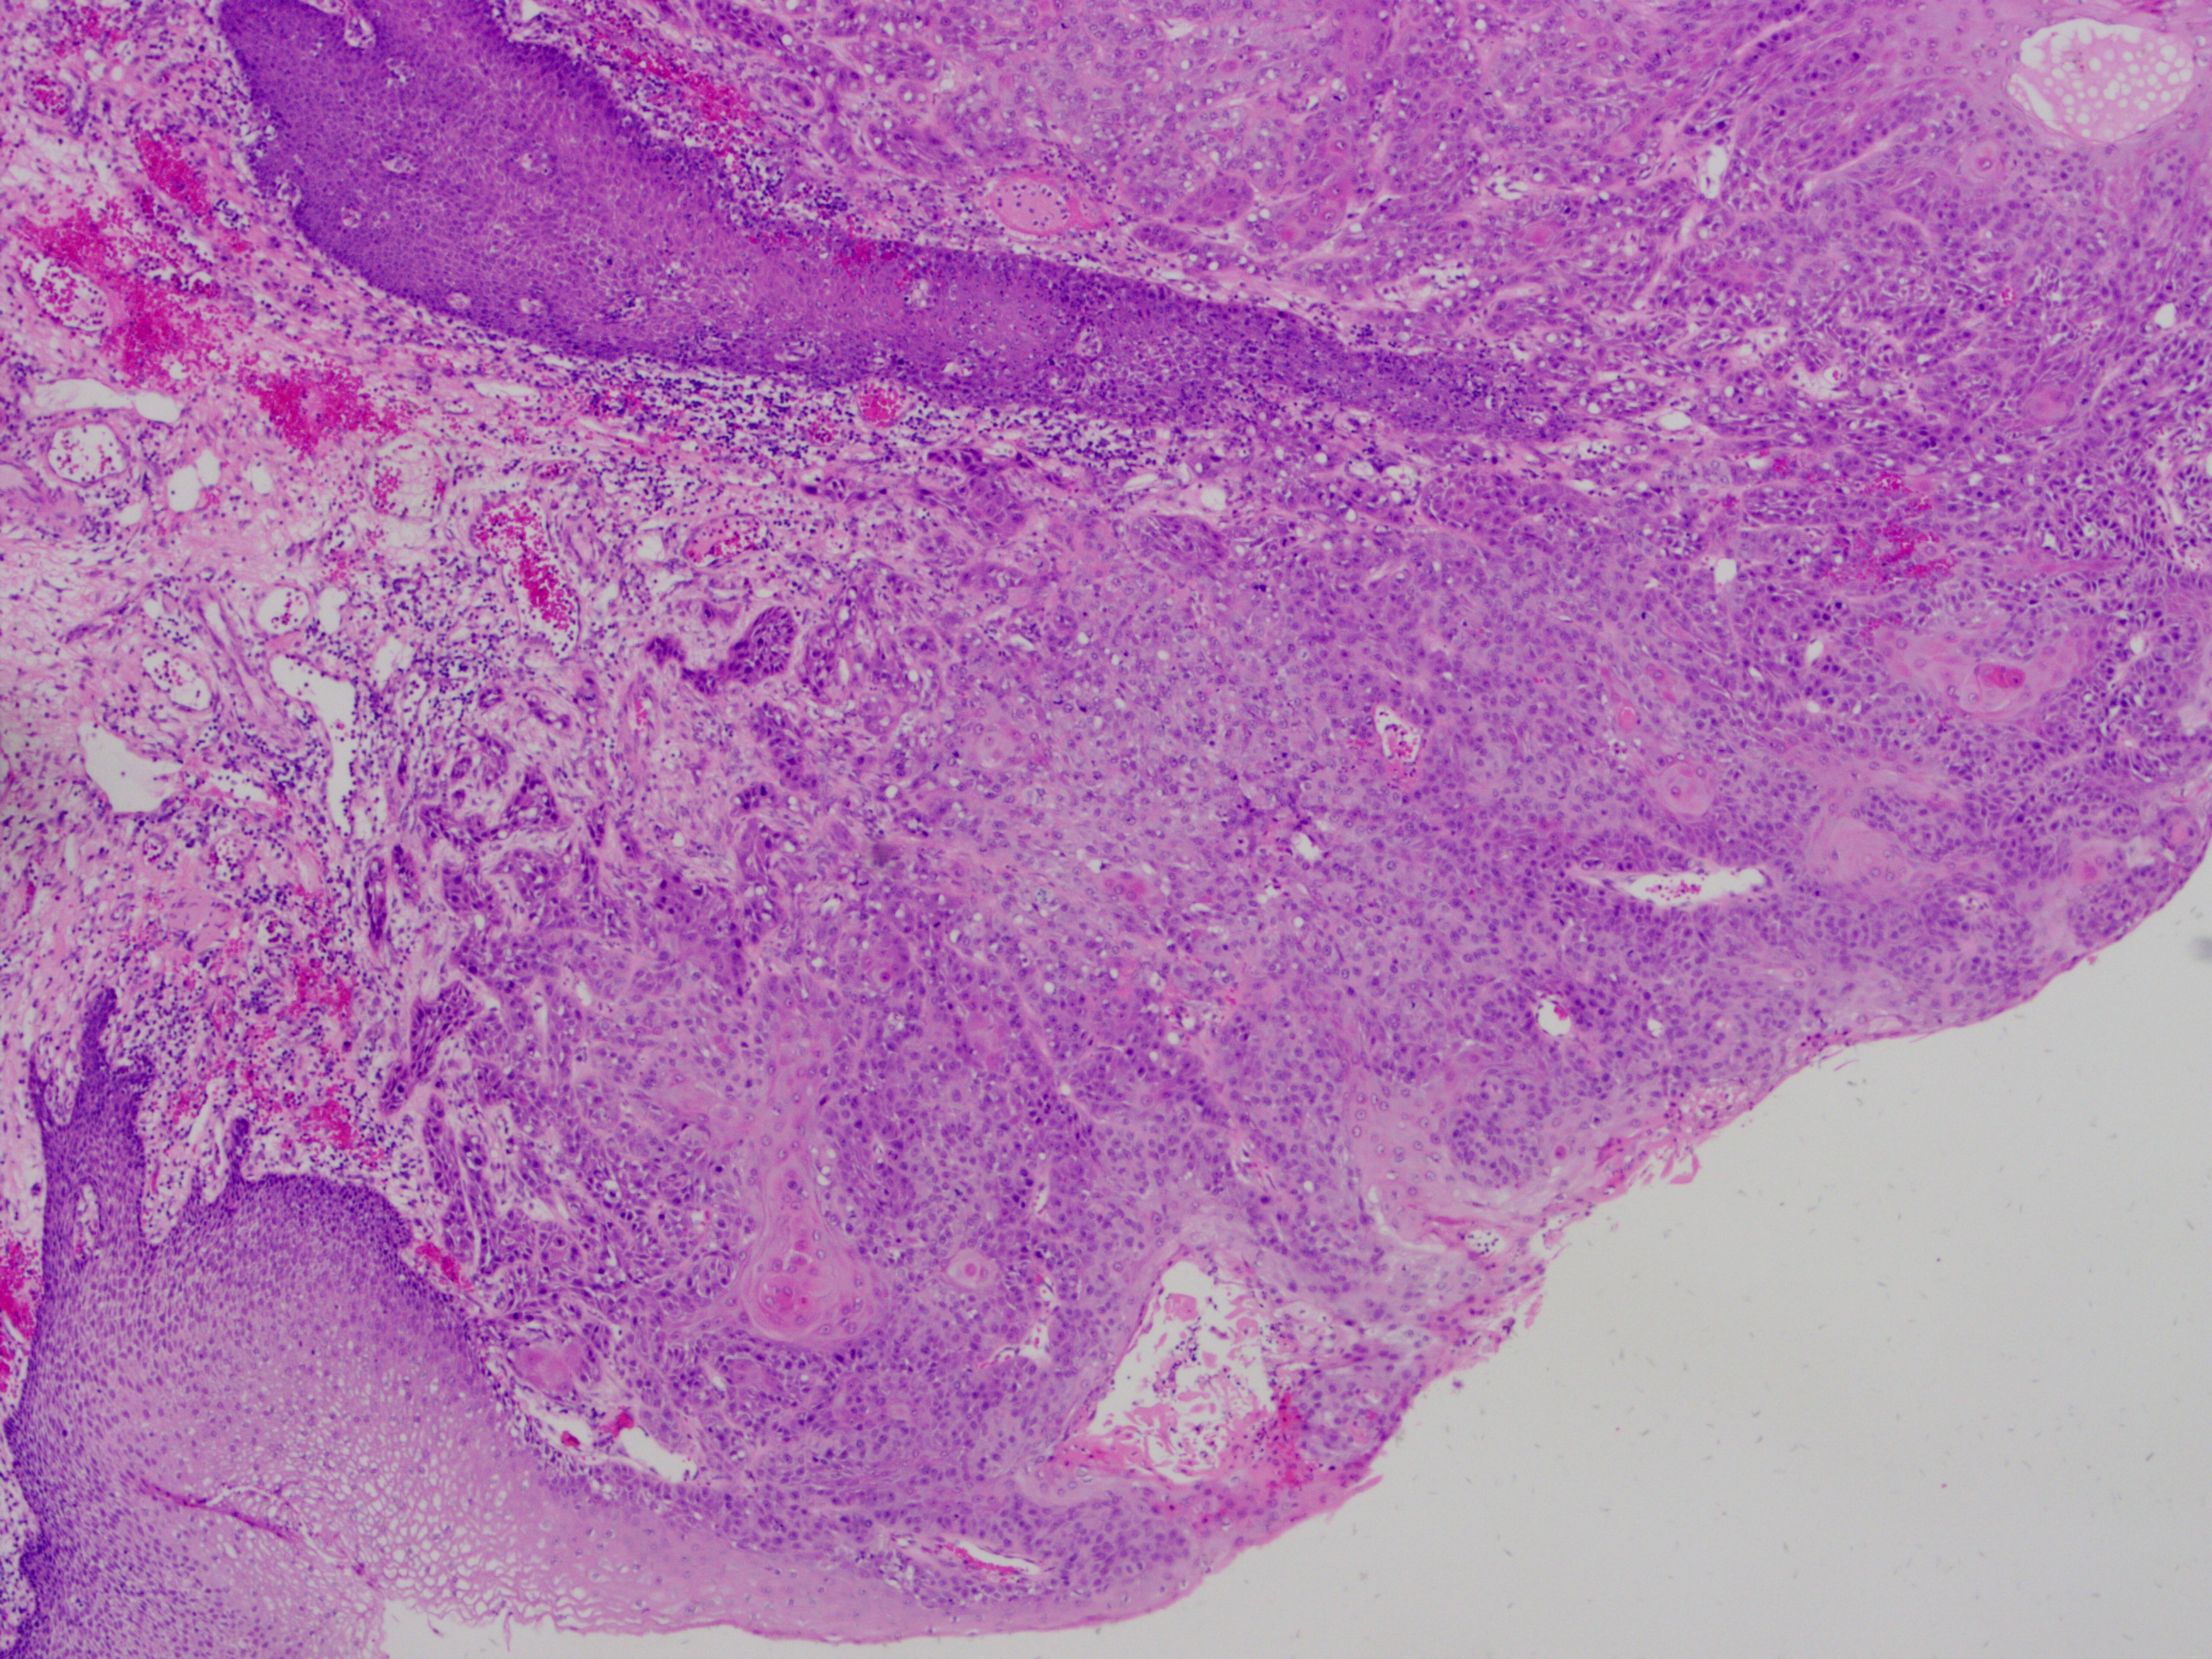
Image 1: H&E stain, original magnification ×40.
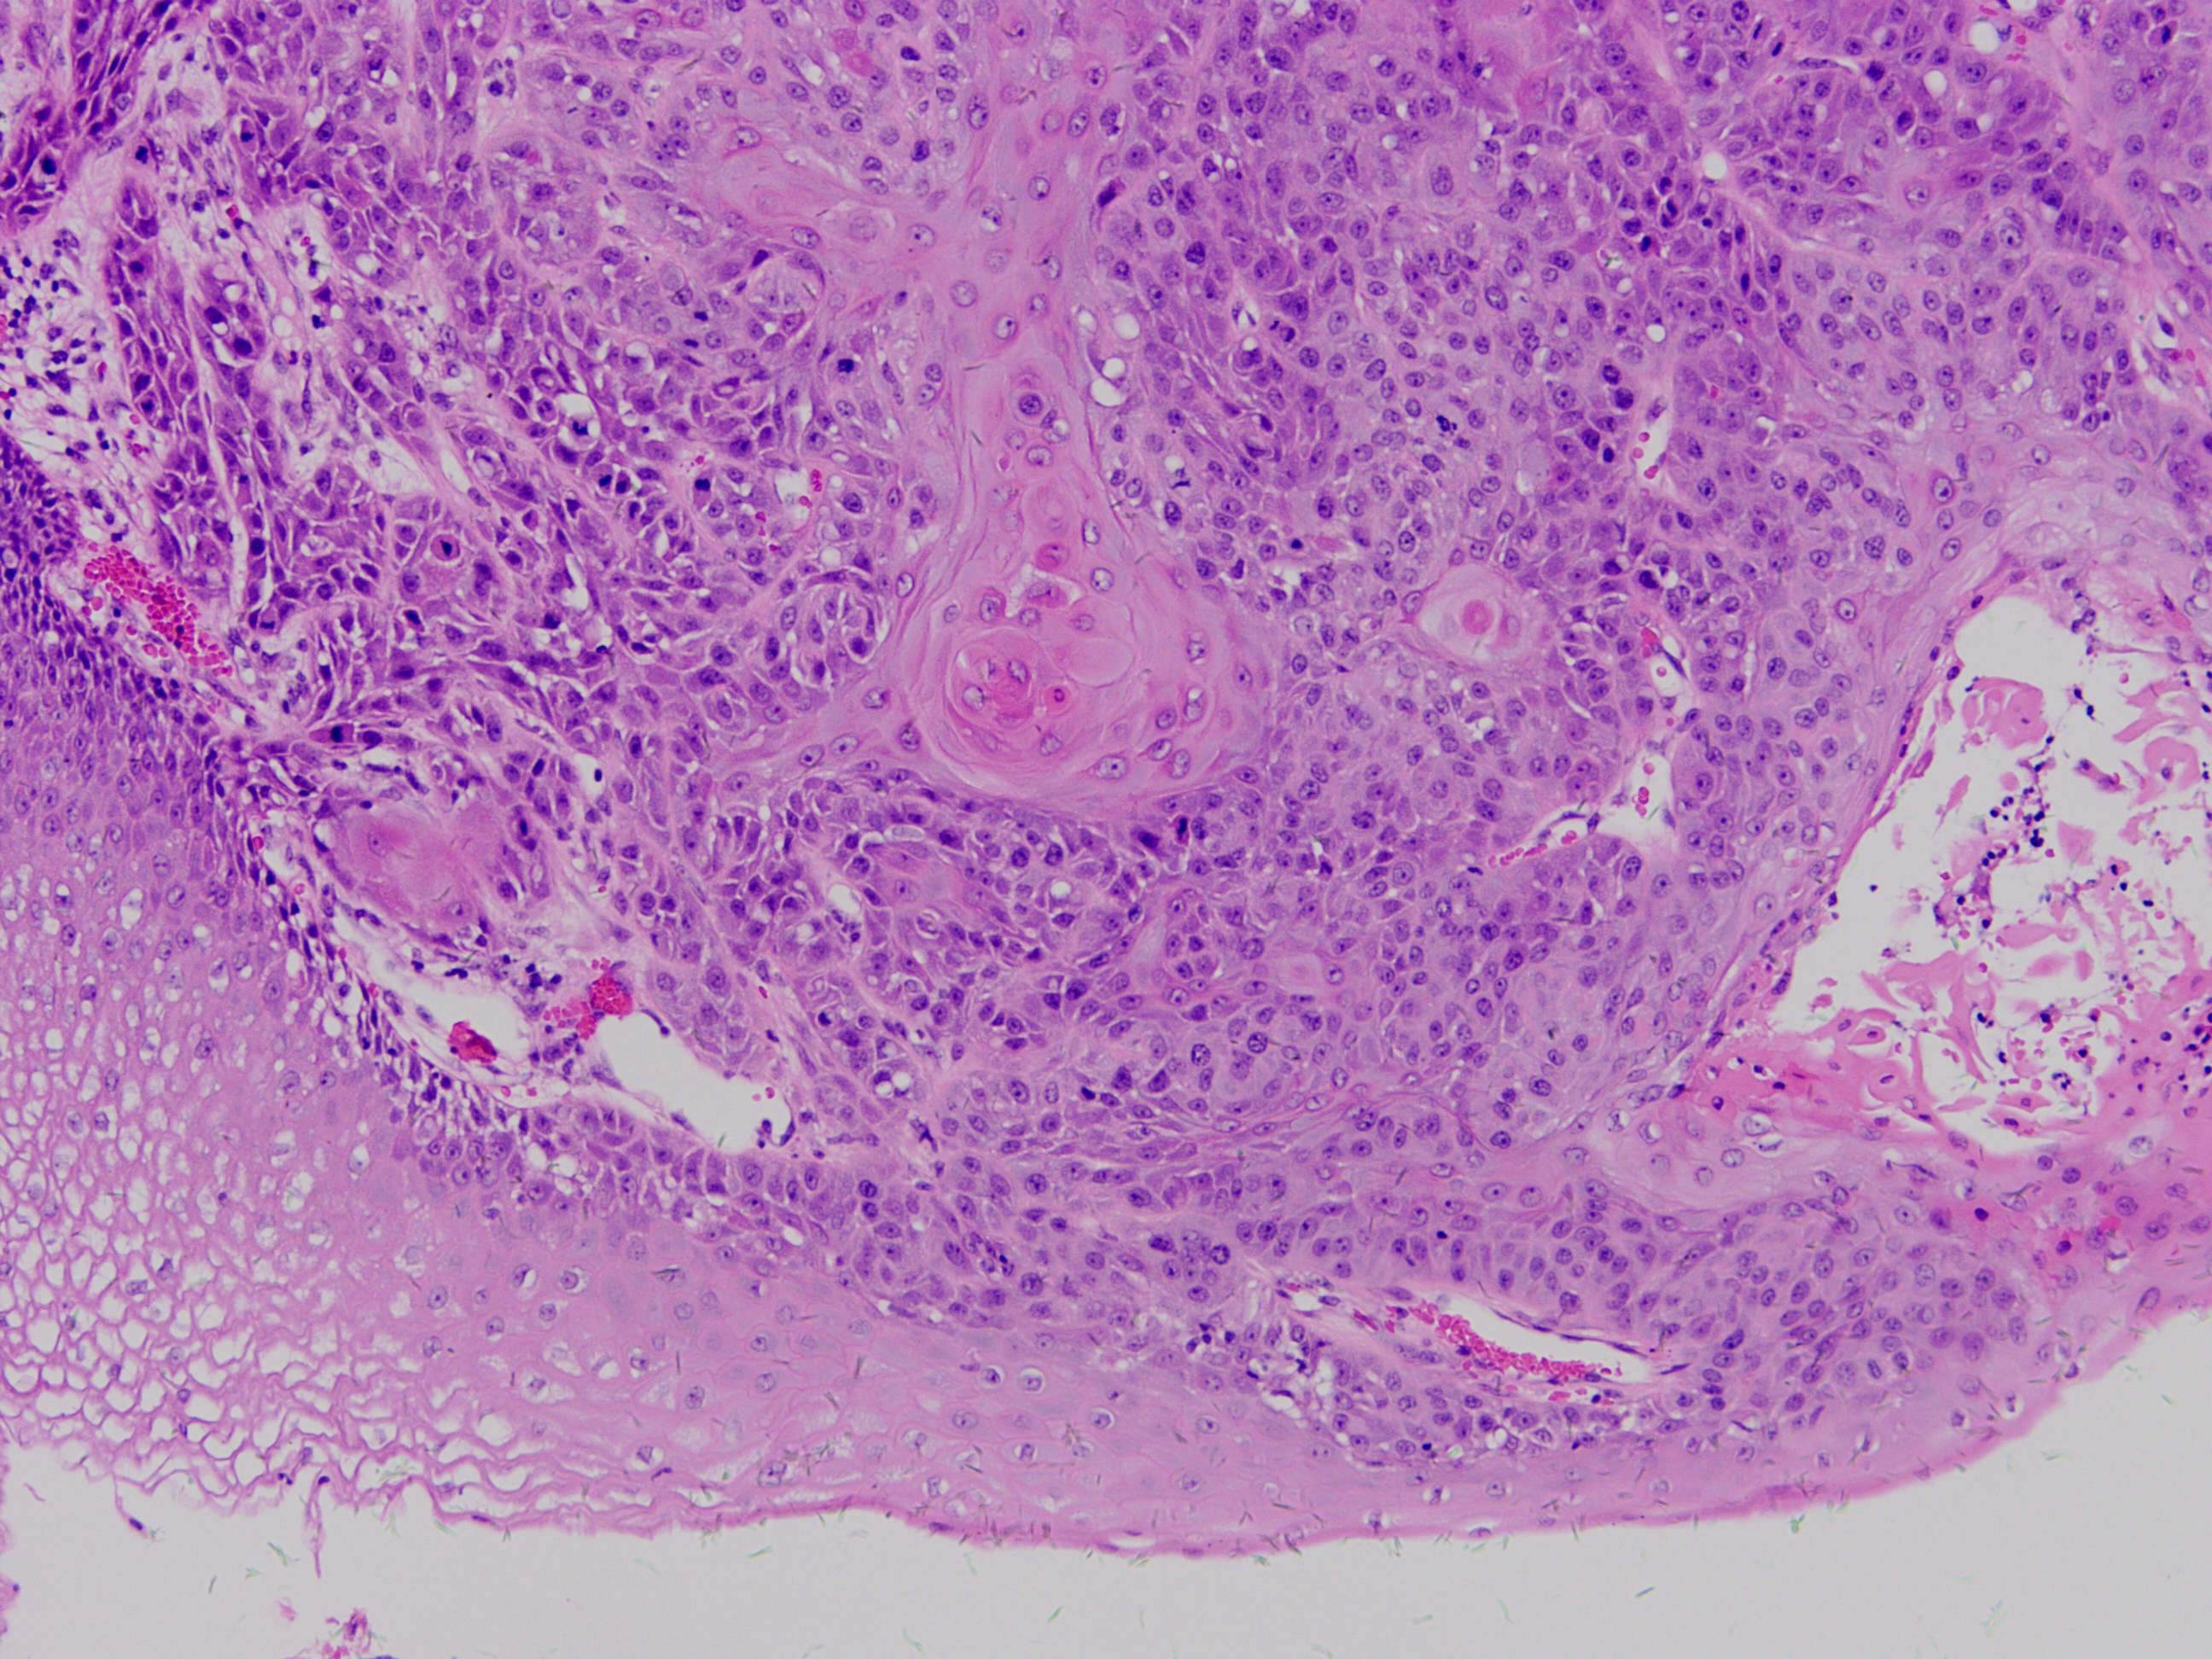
Image 2: H&E stain, original magnification ×100.
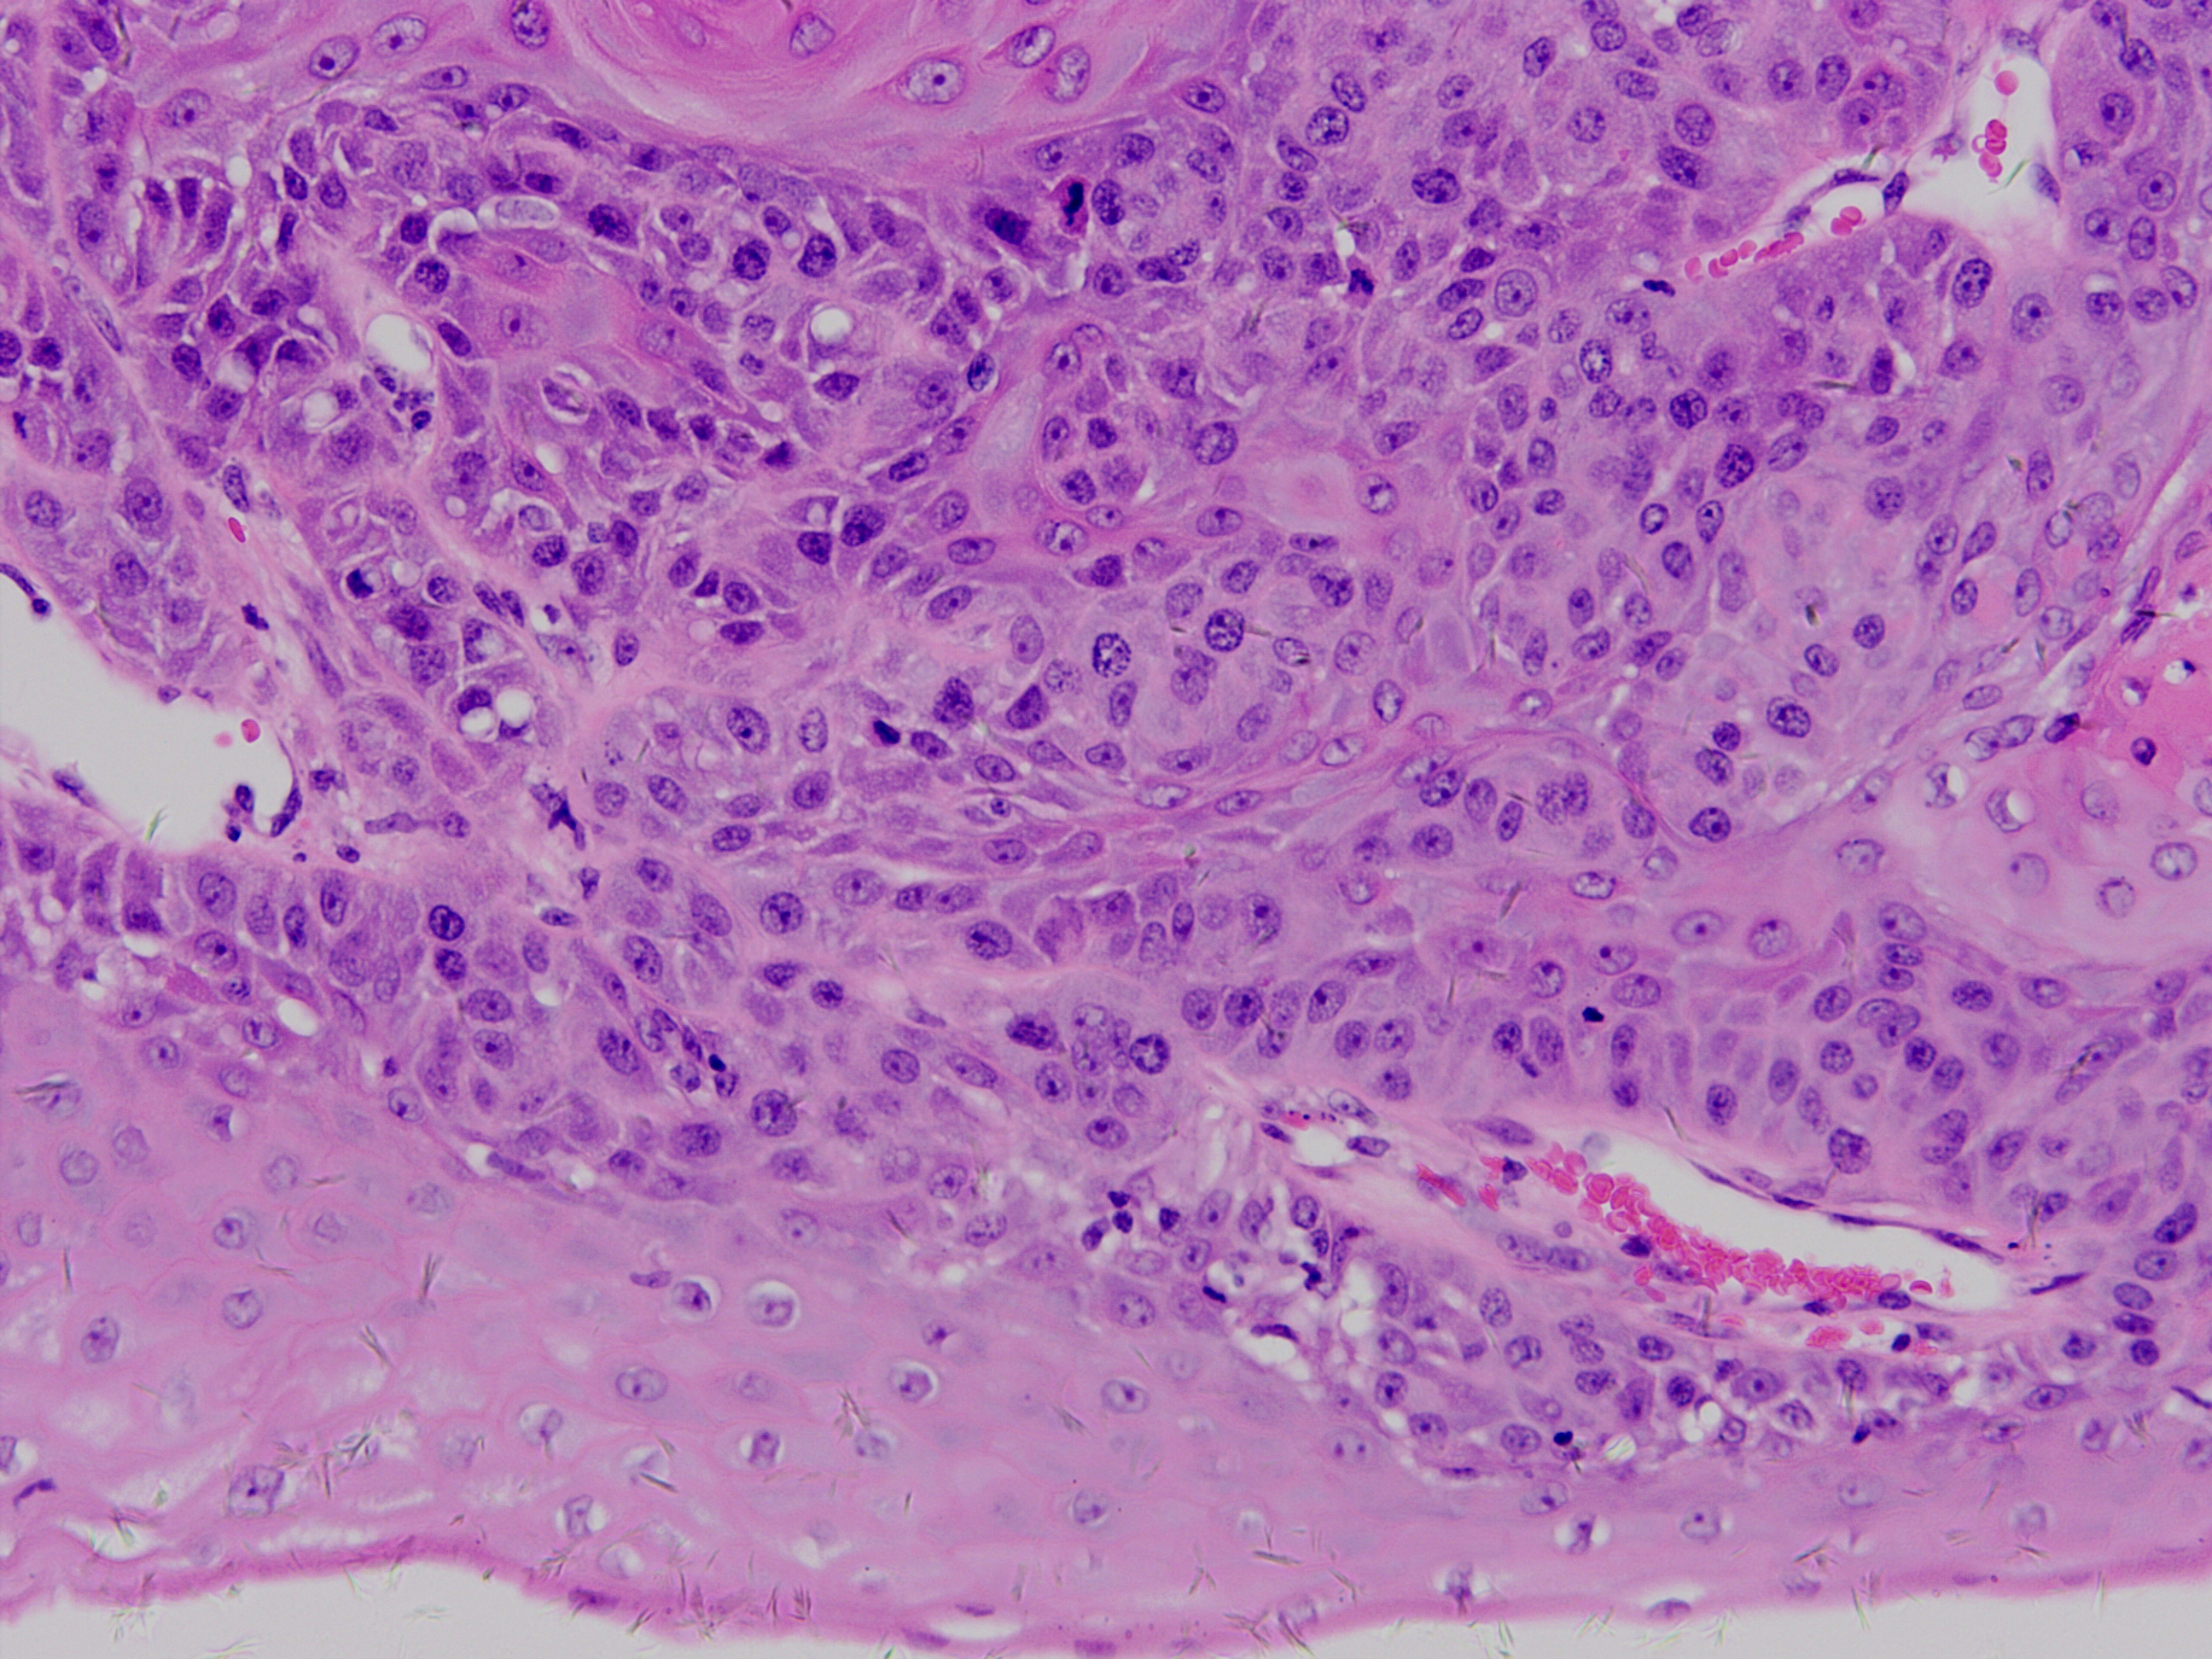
Image 3: H&E stain, original magnification ×200.
Histology of a lesion of the tongue (H&E). The pathologist photographed the lesion.
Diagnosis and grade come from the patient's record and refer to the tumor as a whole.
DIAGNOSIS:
Squamous cell carcinoma, moderately differentiated.